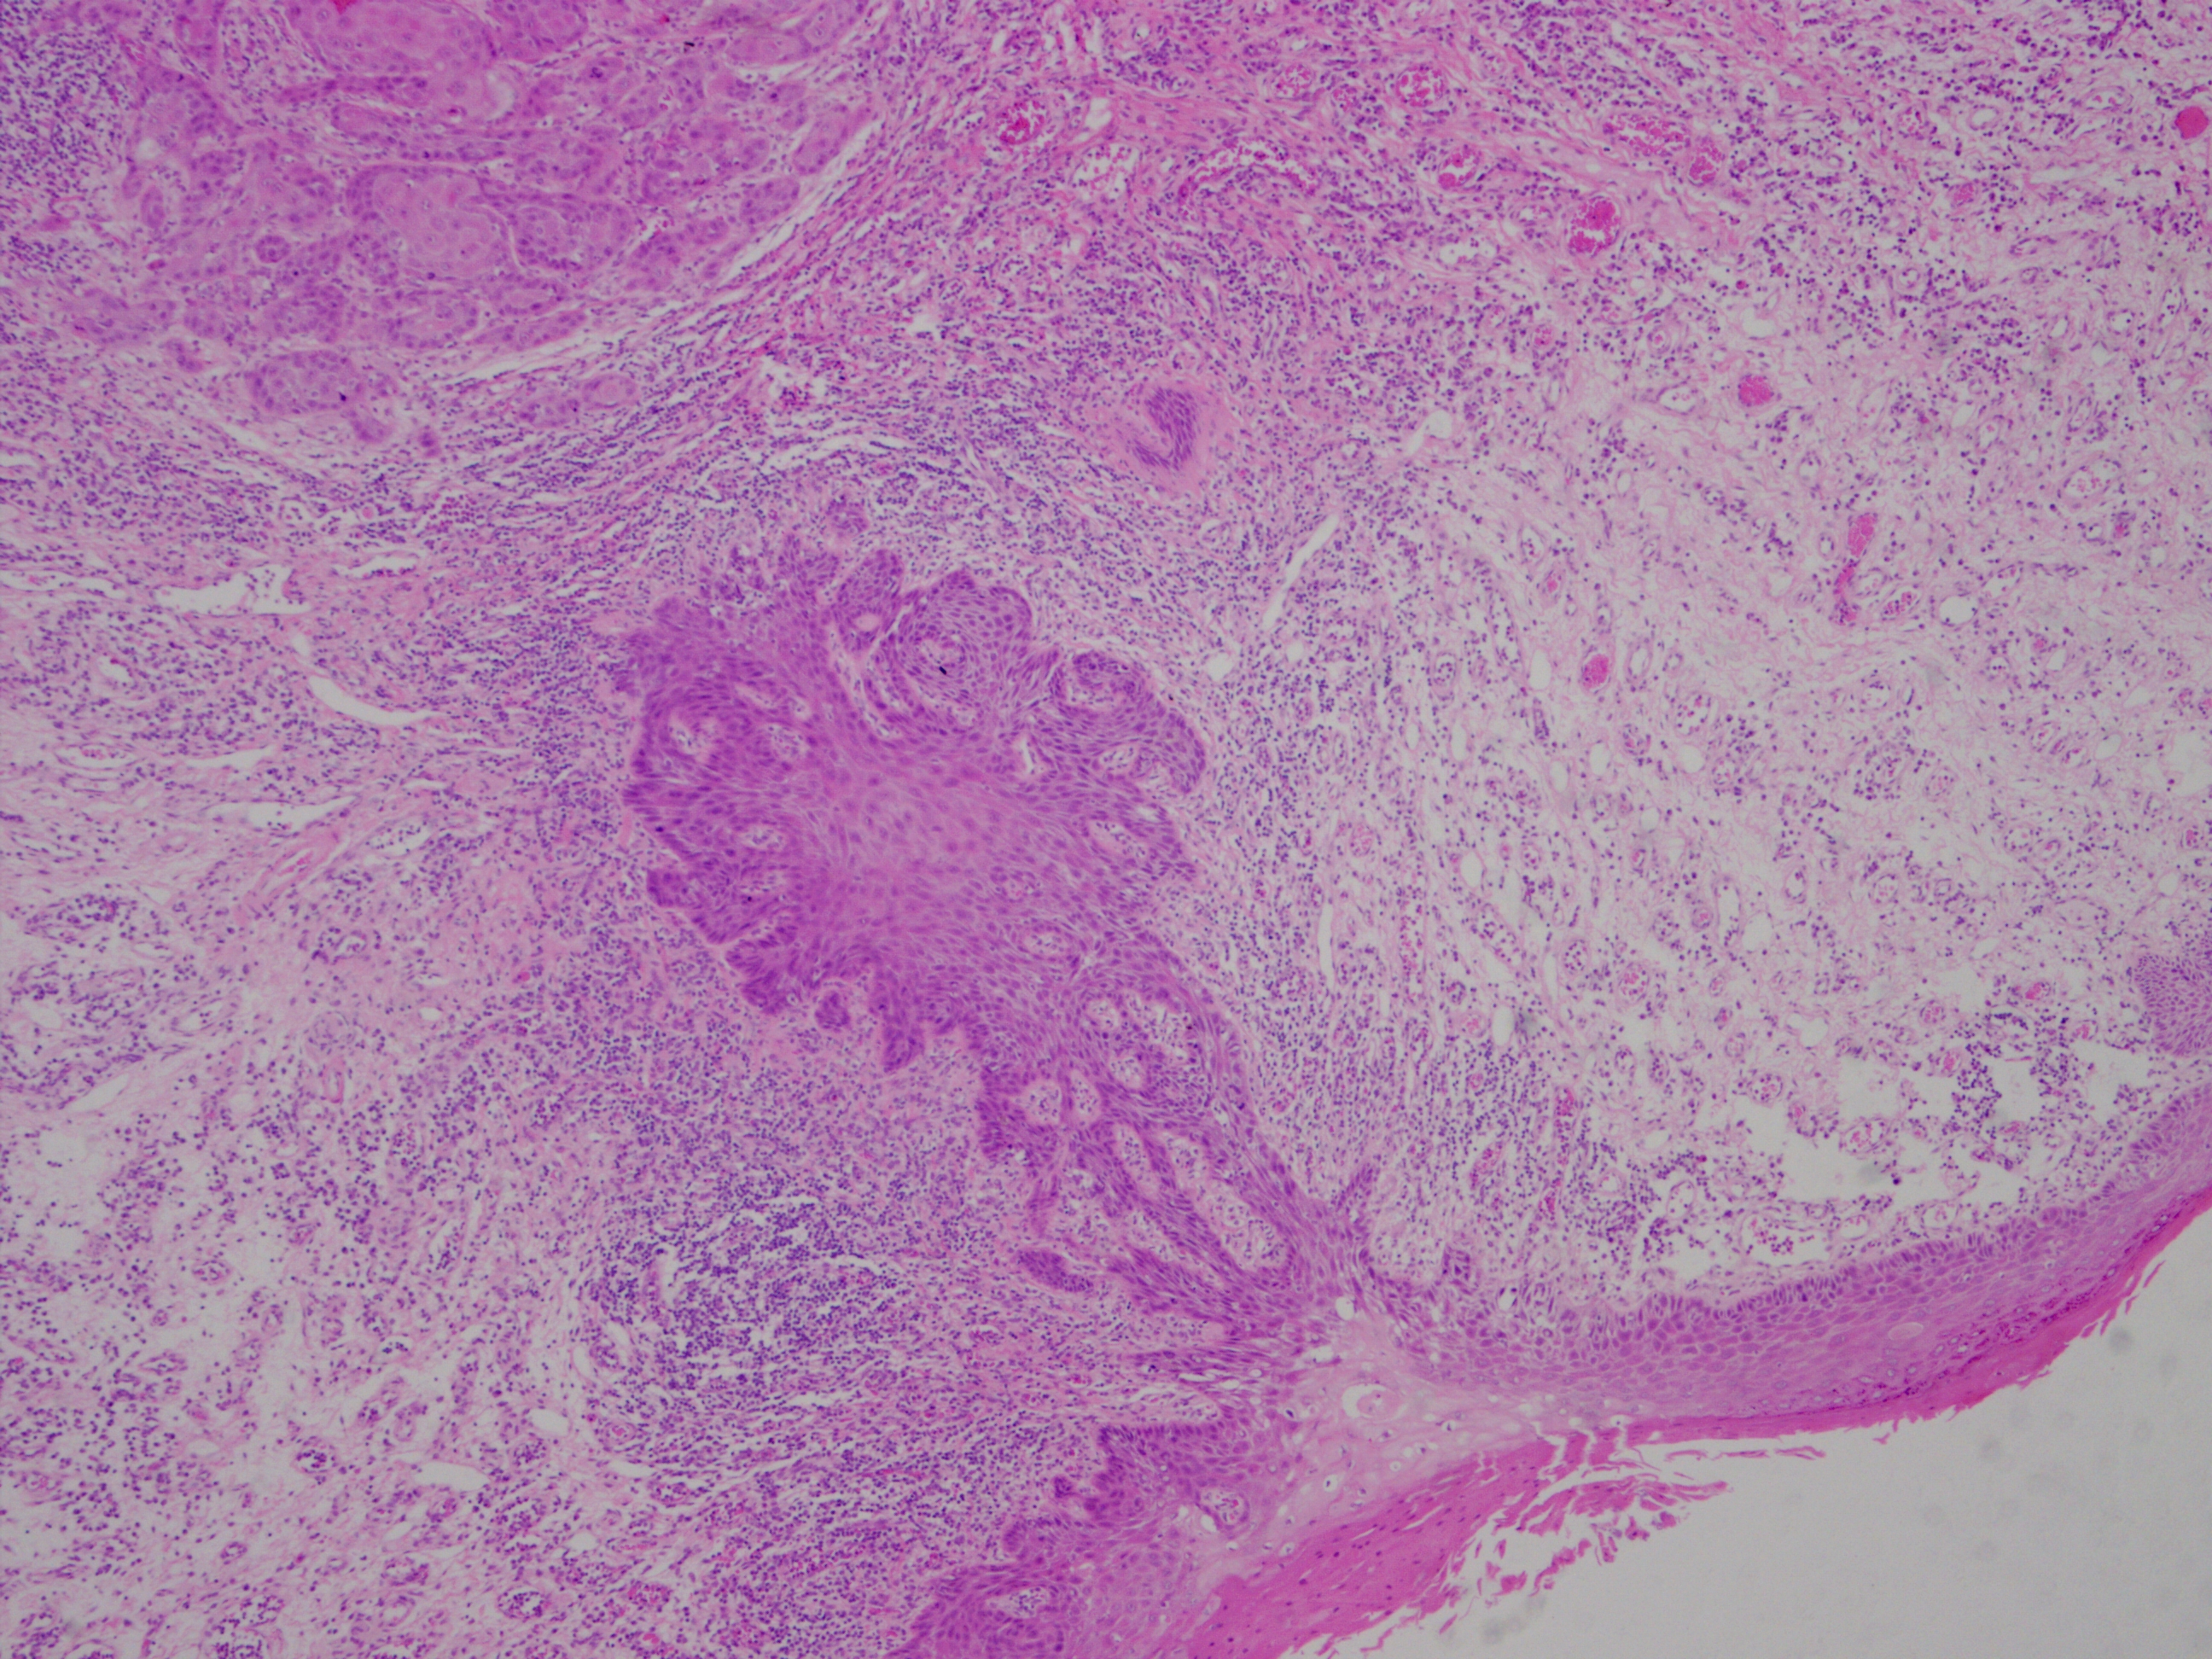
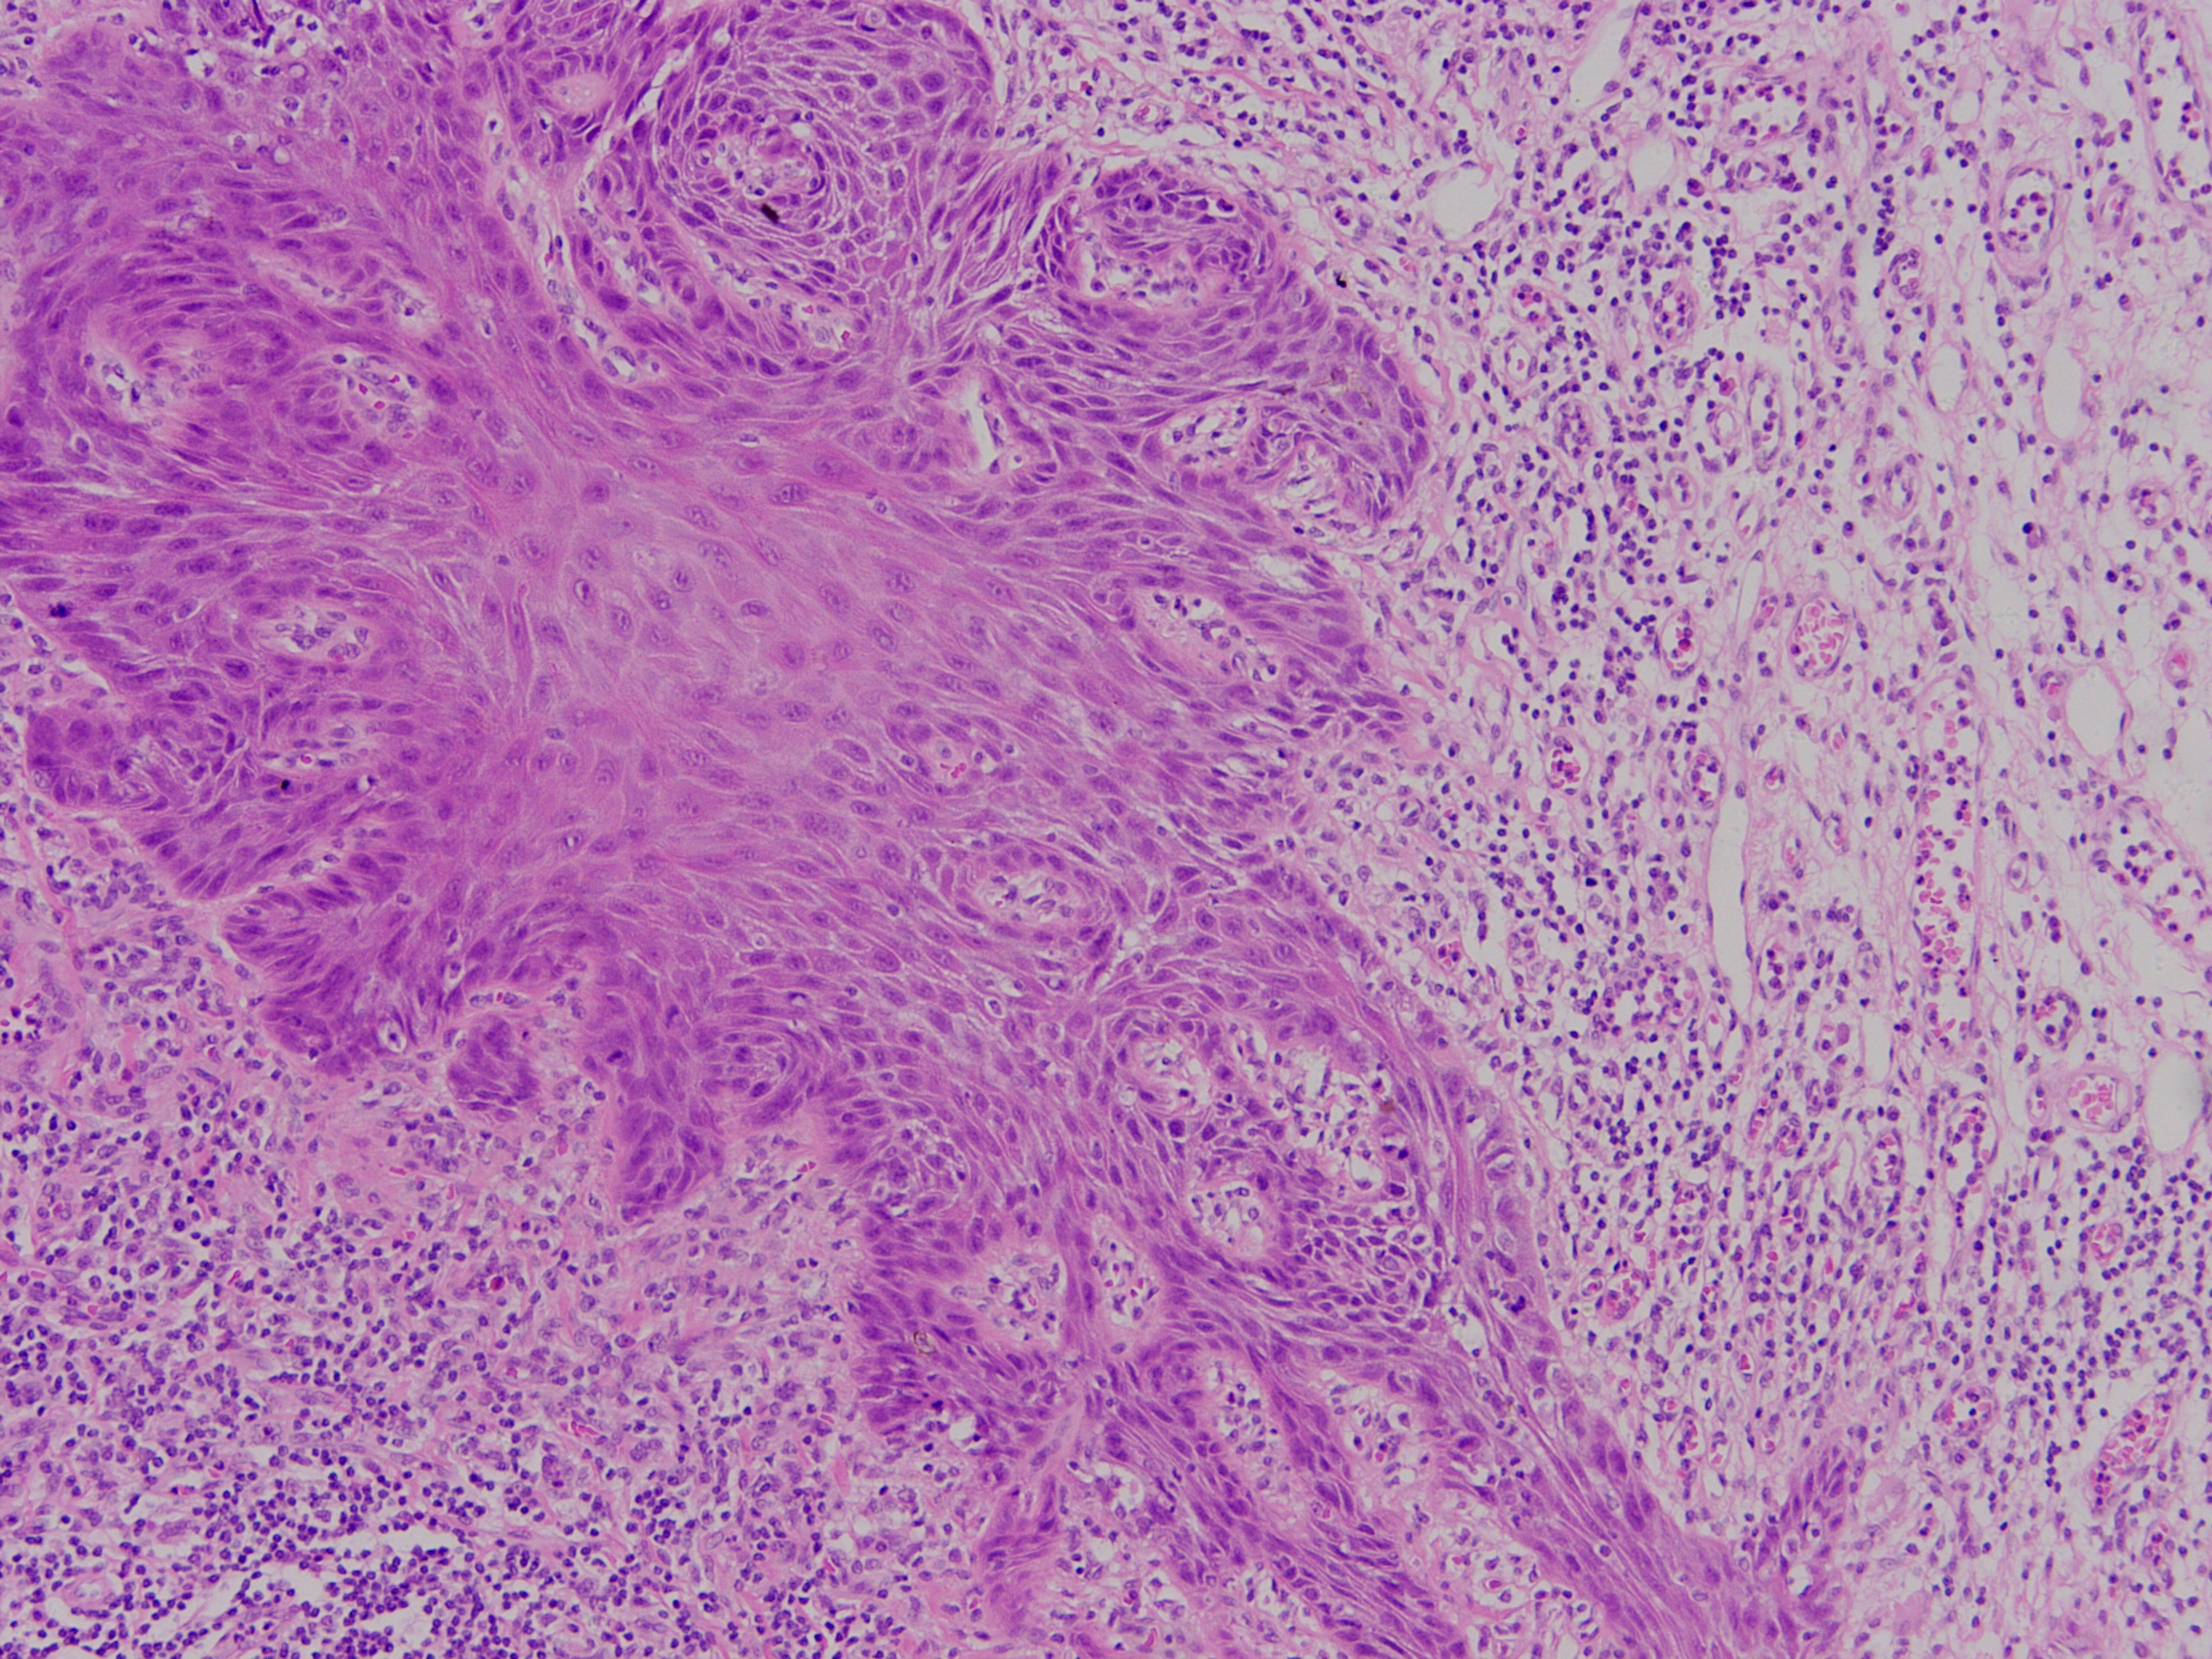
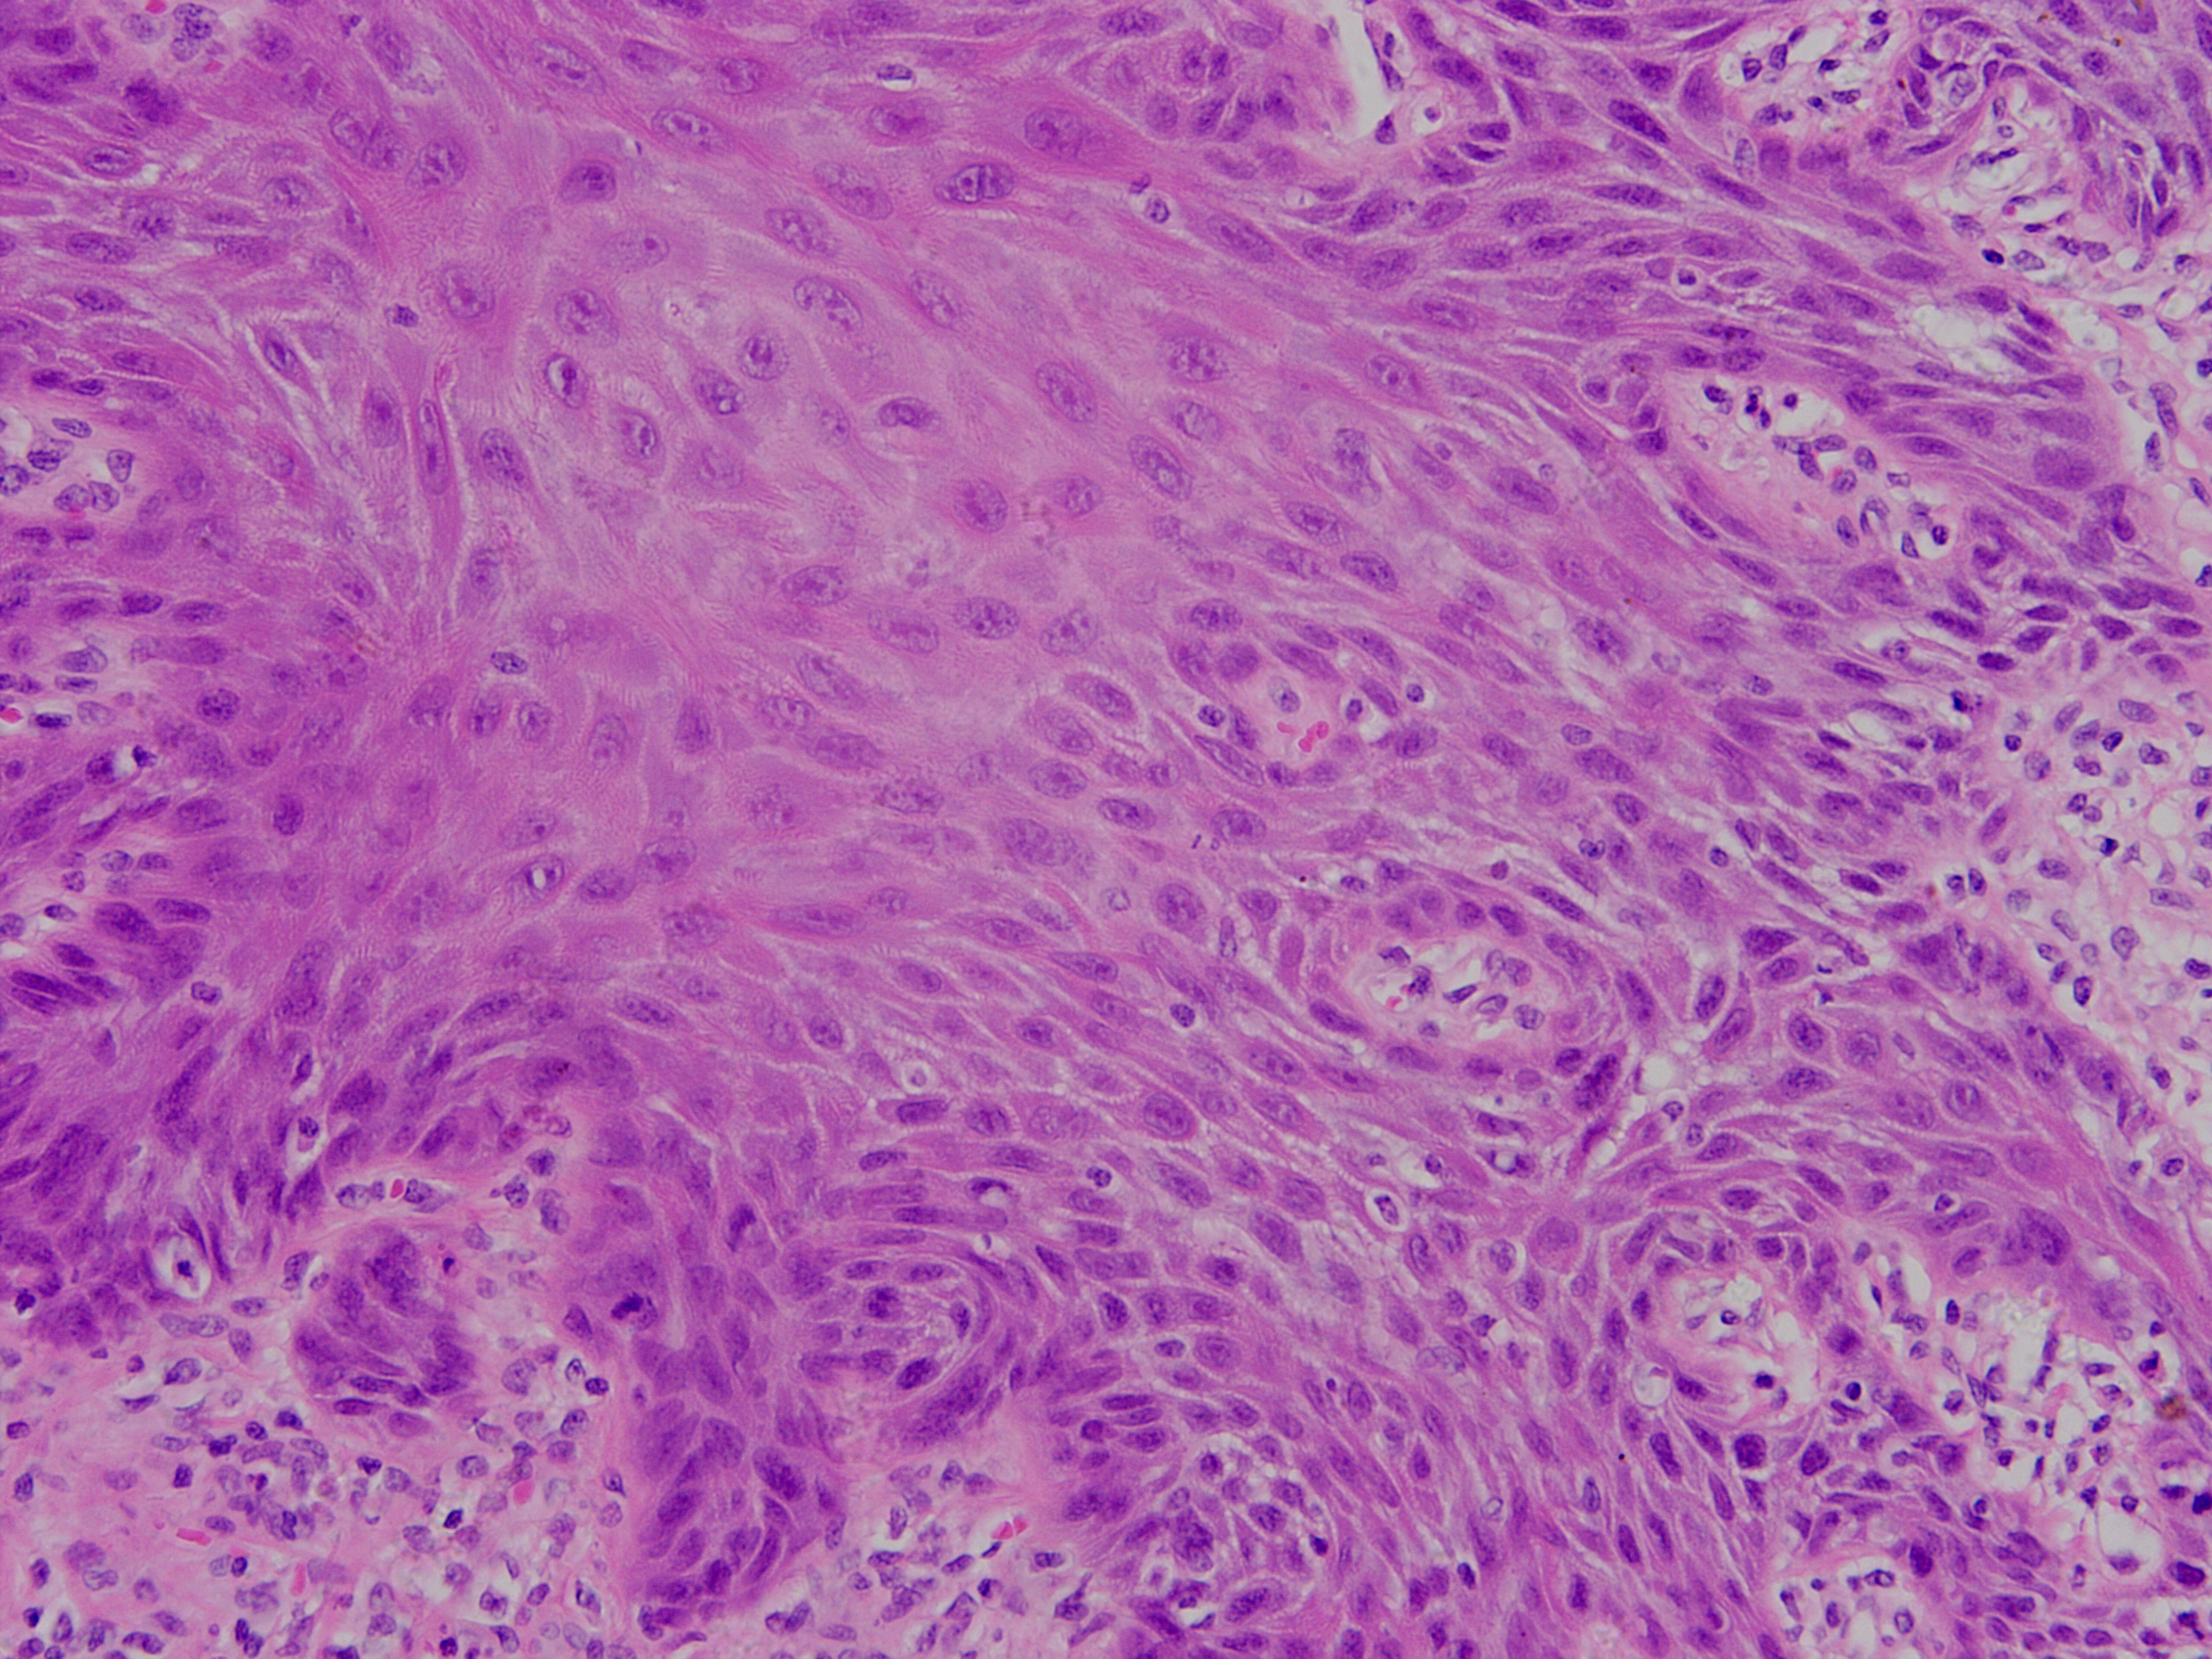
Formalin-fixed, paraffin-embedded tissue from the inner cheek, stained with H&E; three views of one area from the tumor at original magnifications of x40, x100 and x200, in that order.
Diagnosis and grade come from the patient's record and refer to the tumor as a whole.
The tumor was diagnosed as oral squamous cell carcinoma, well differentiated.